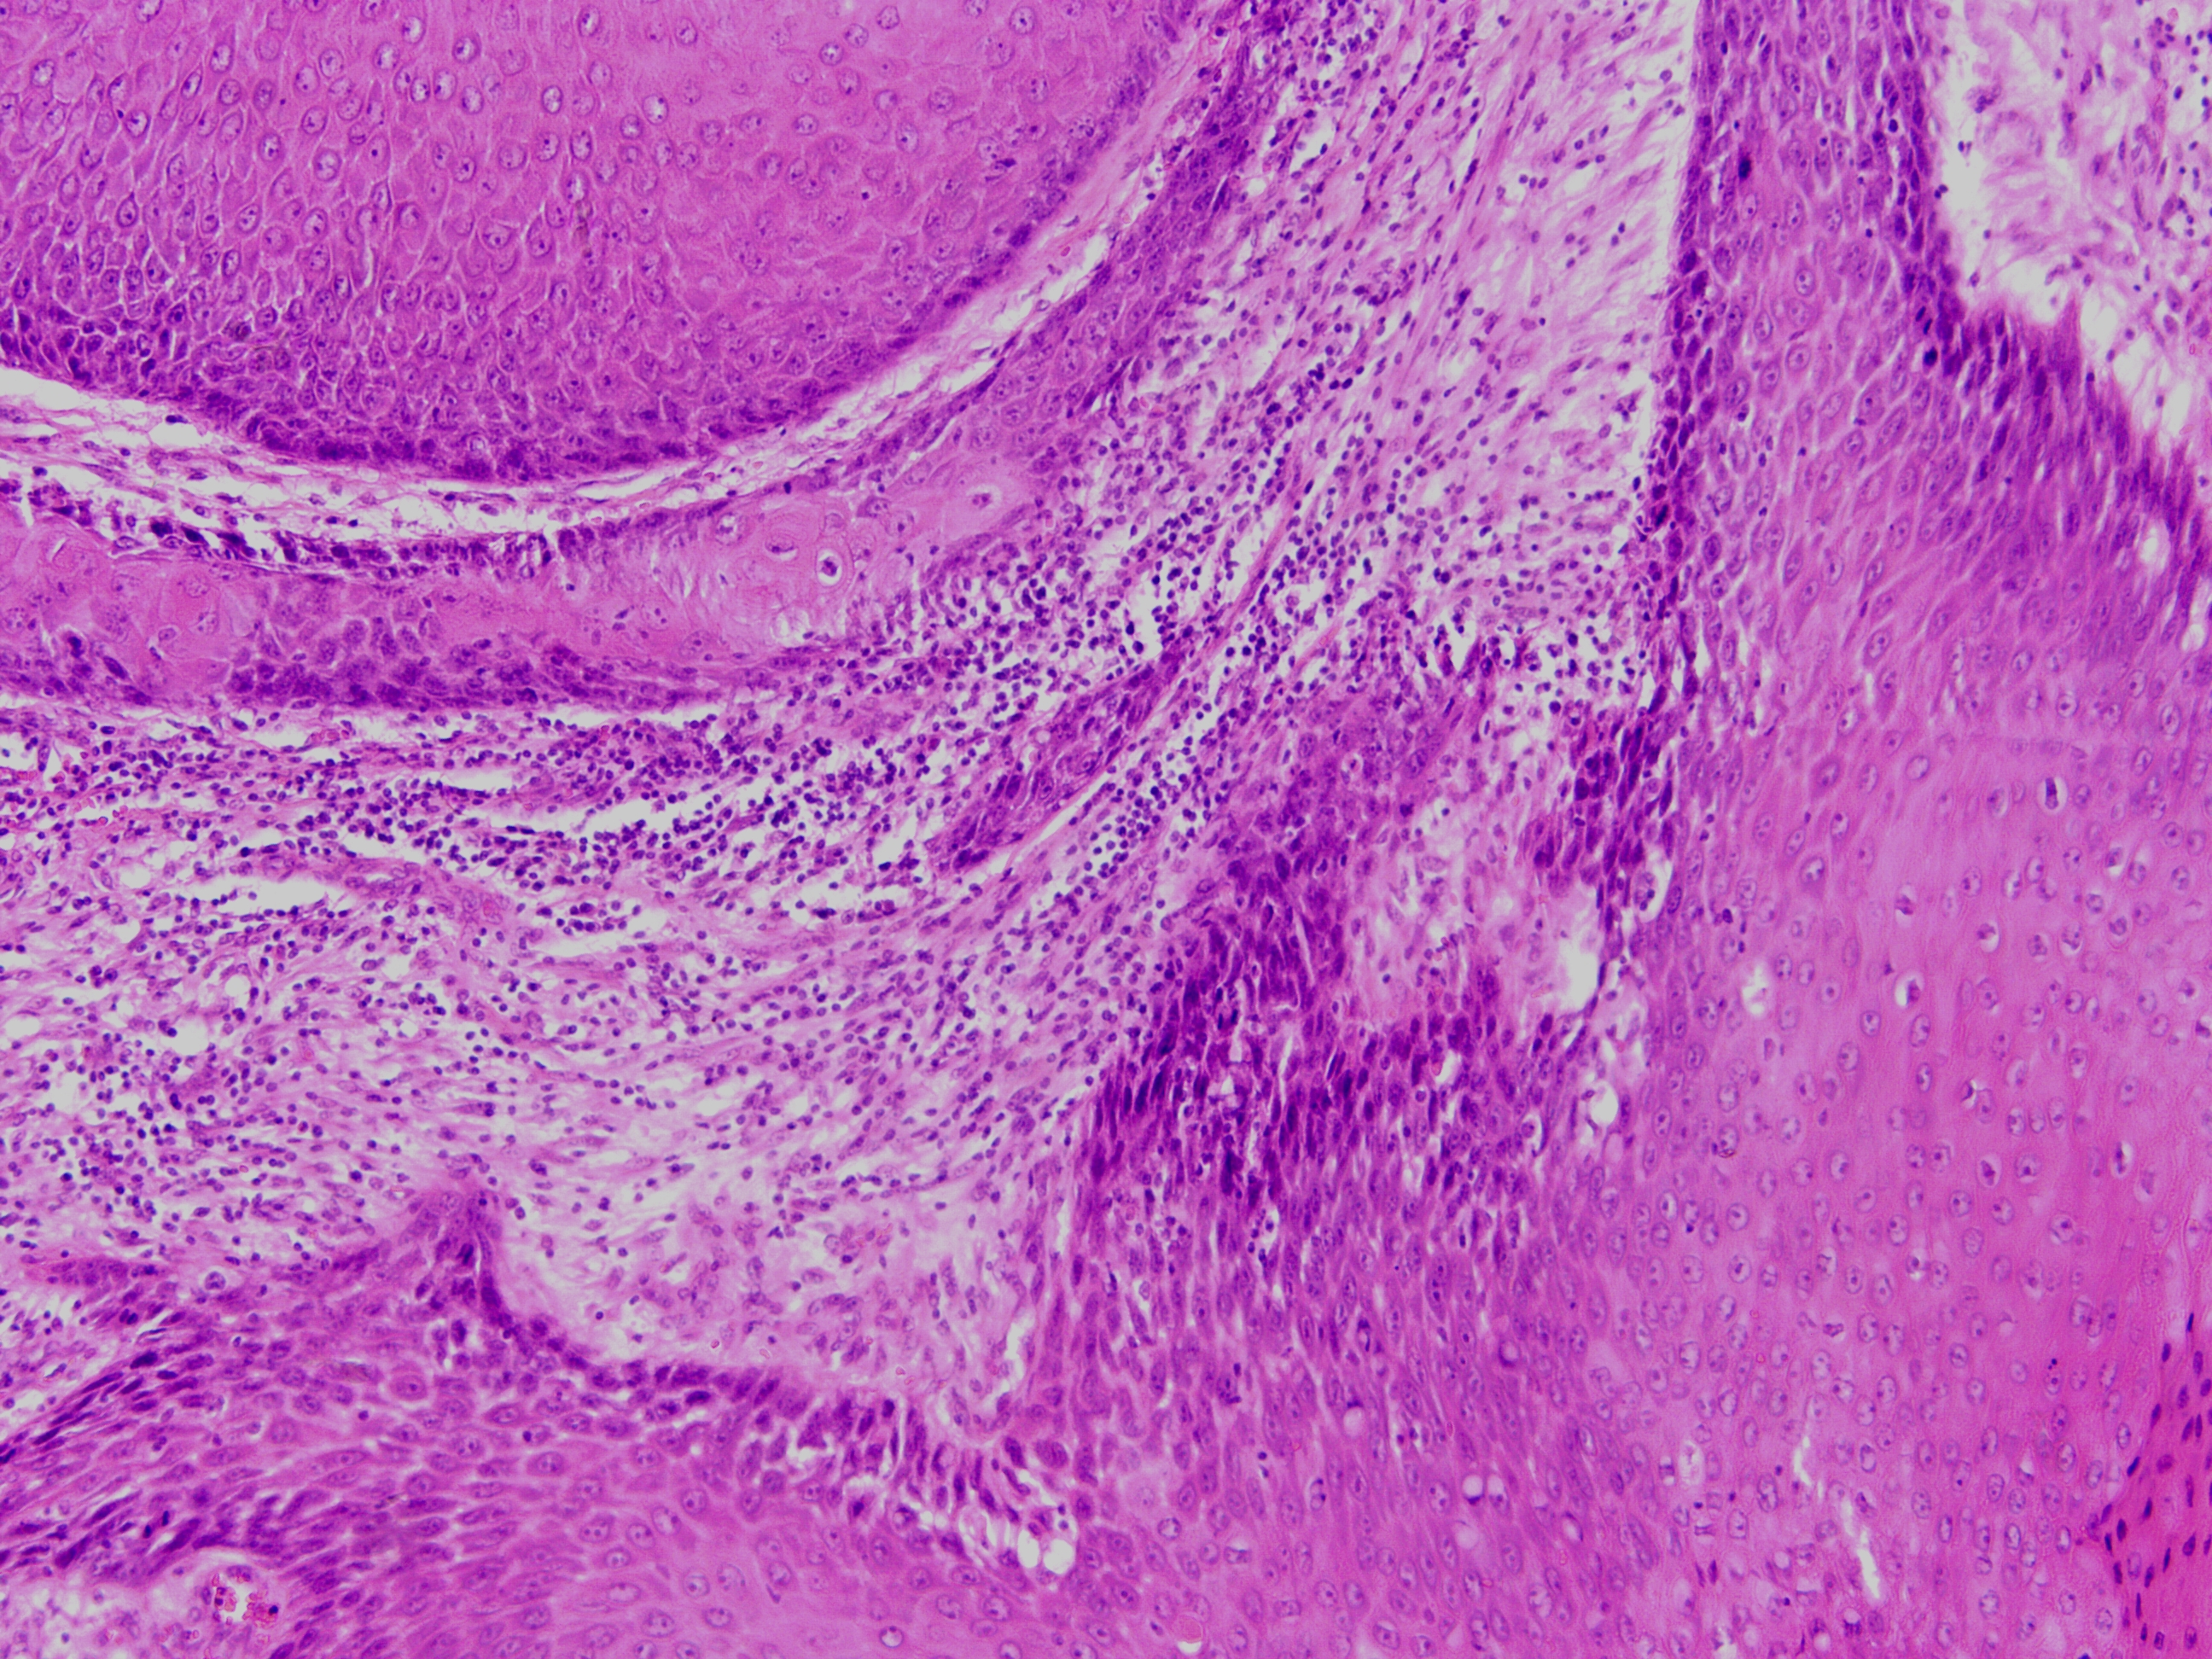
Figure 1. H&E, original magnification x100.
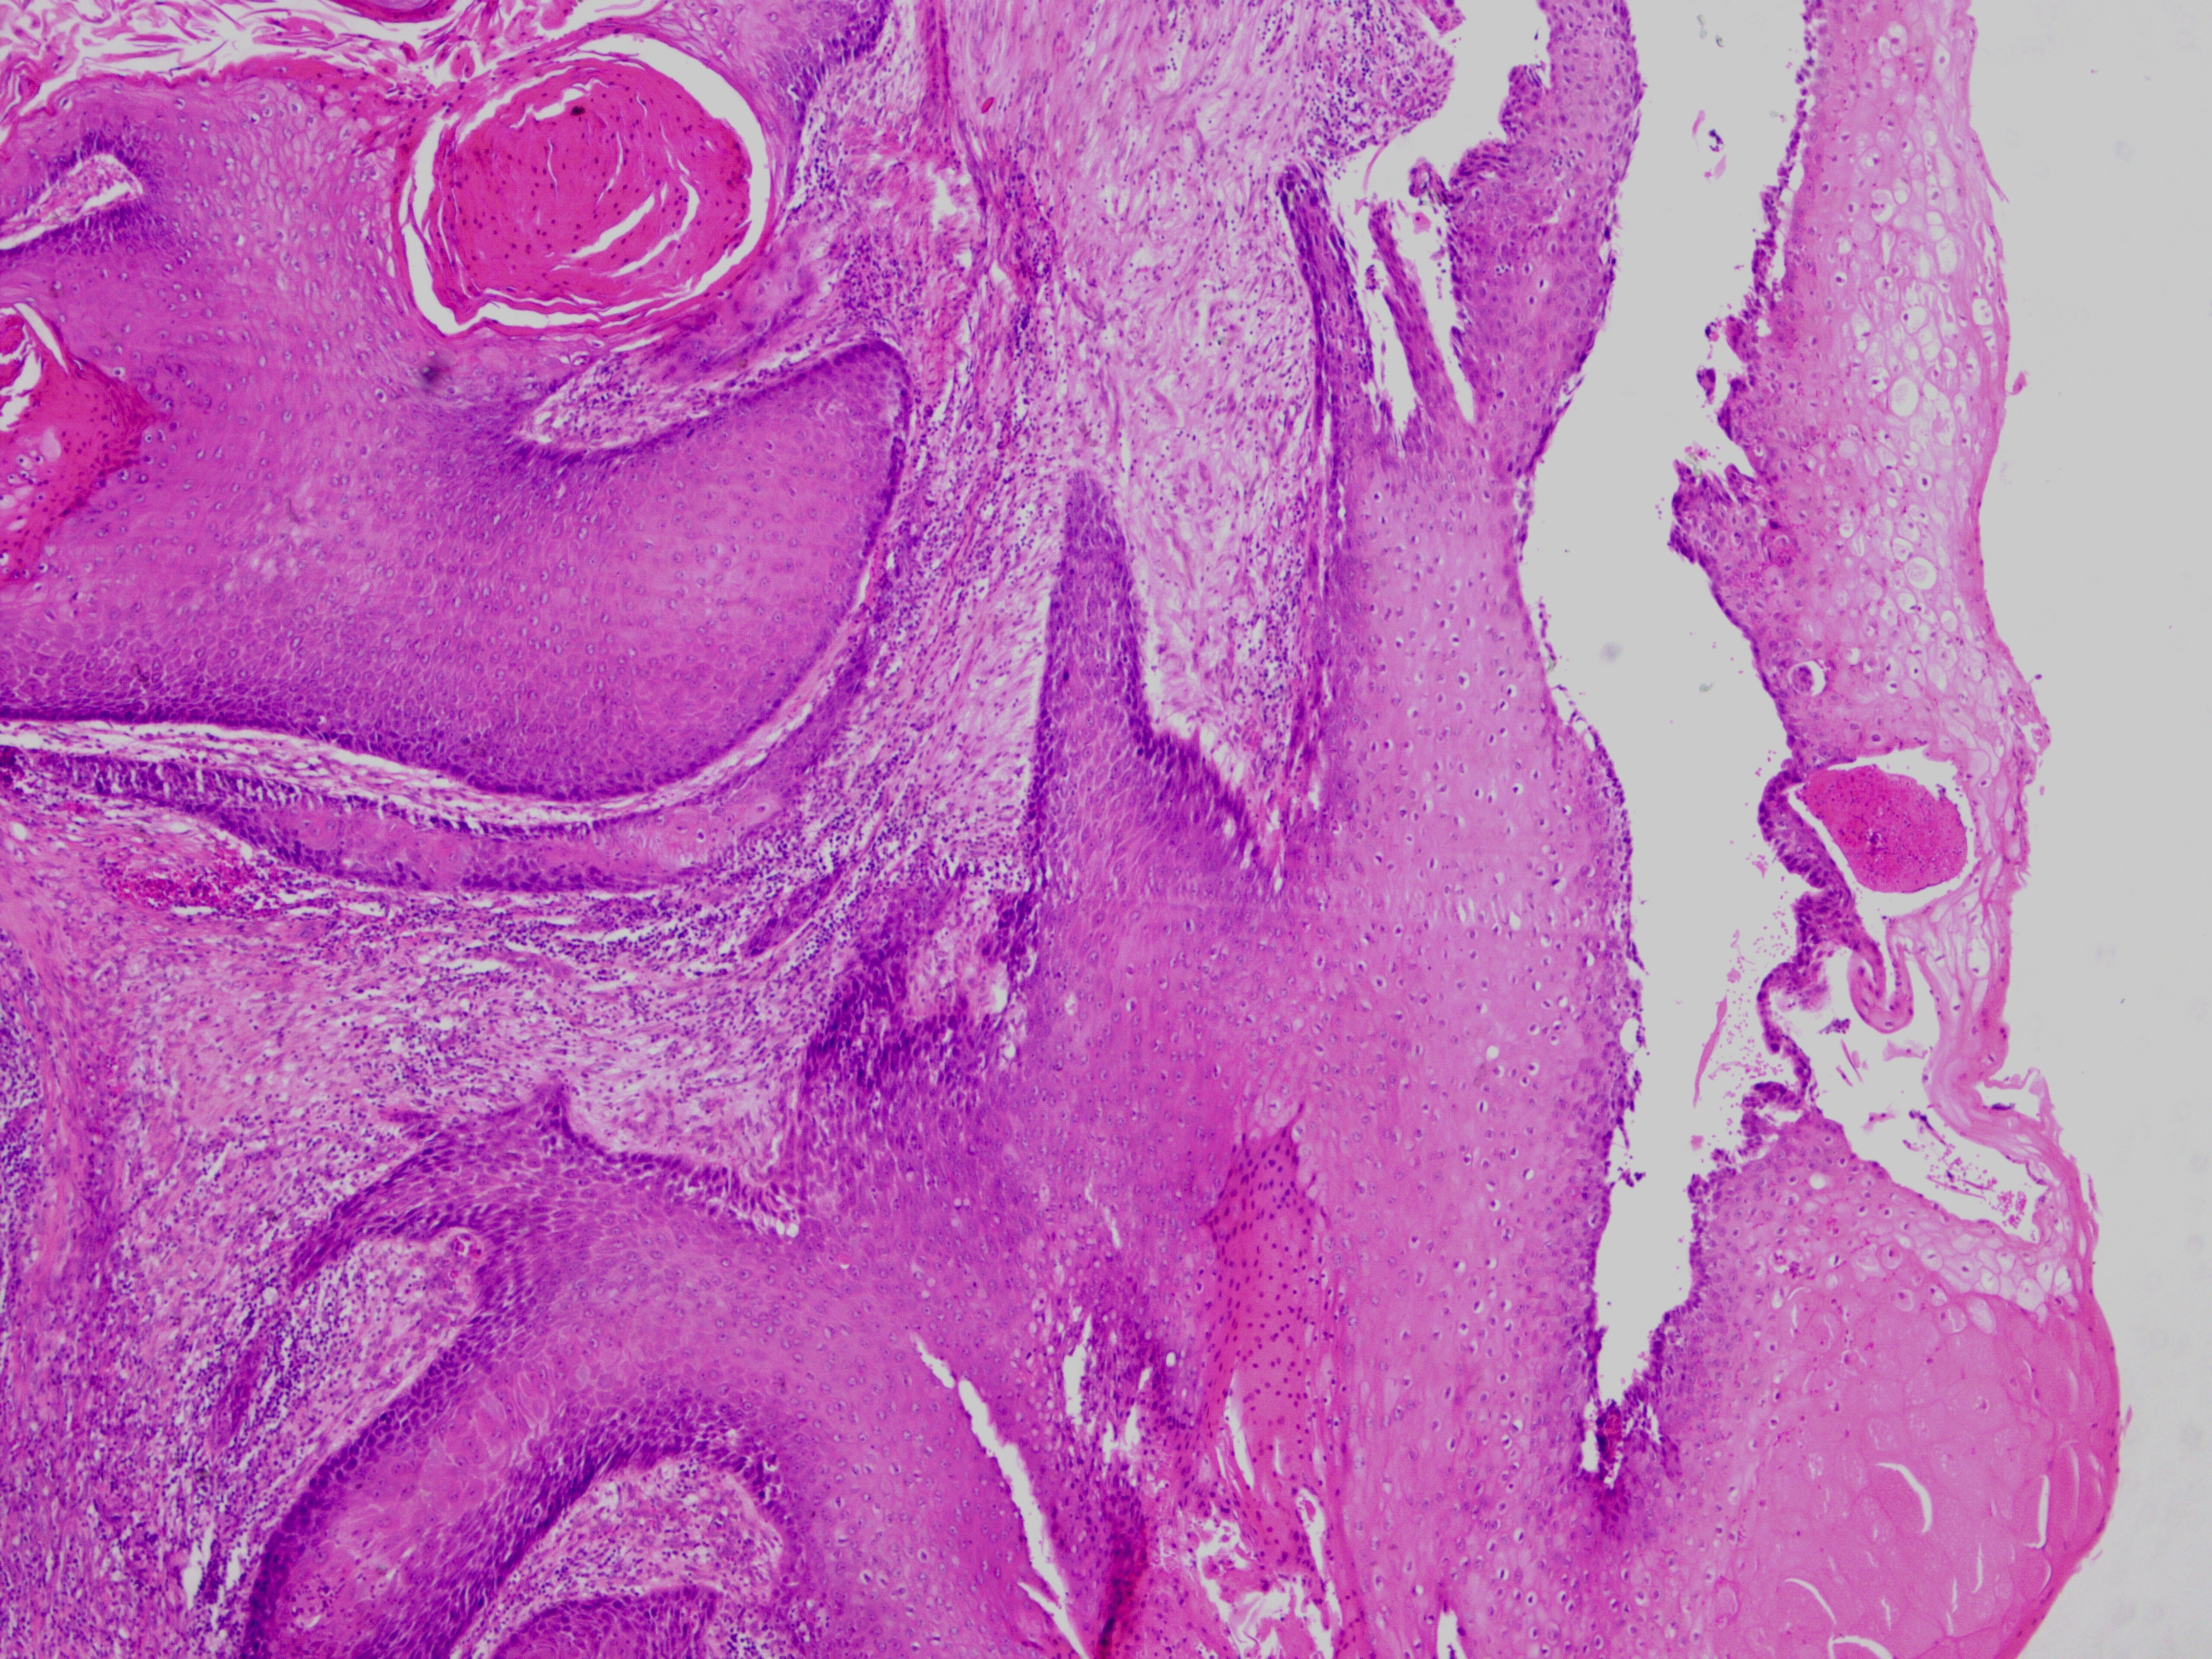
Figure 2. H&E, original magnification x40.
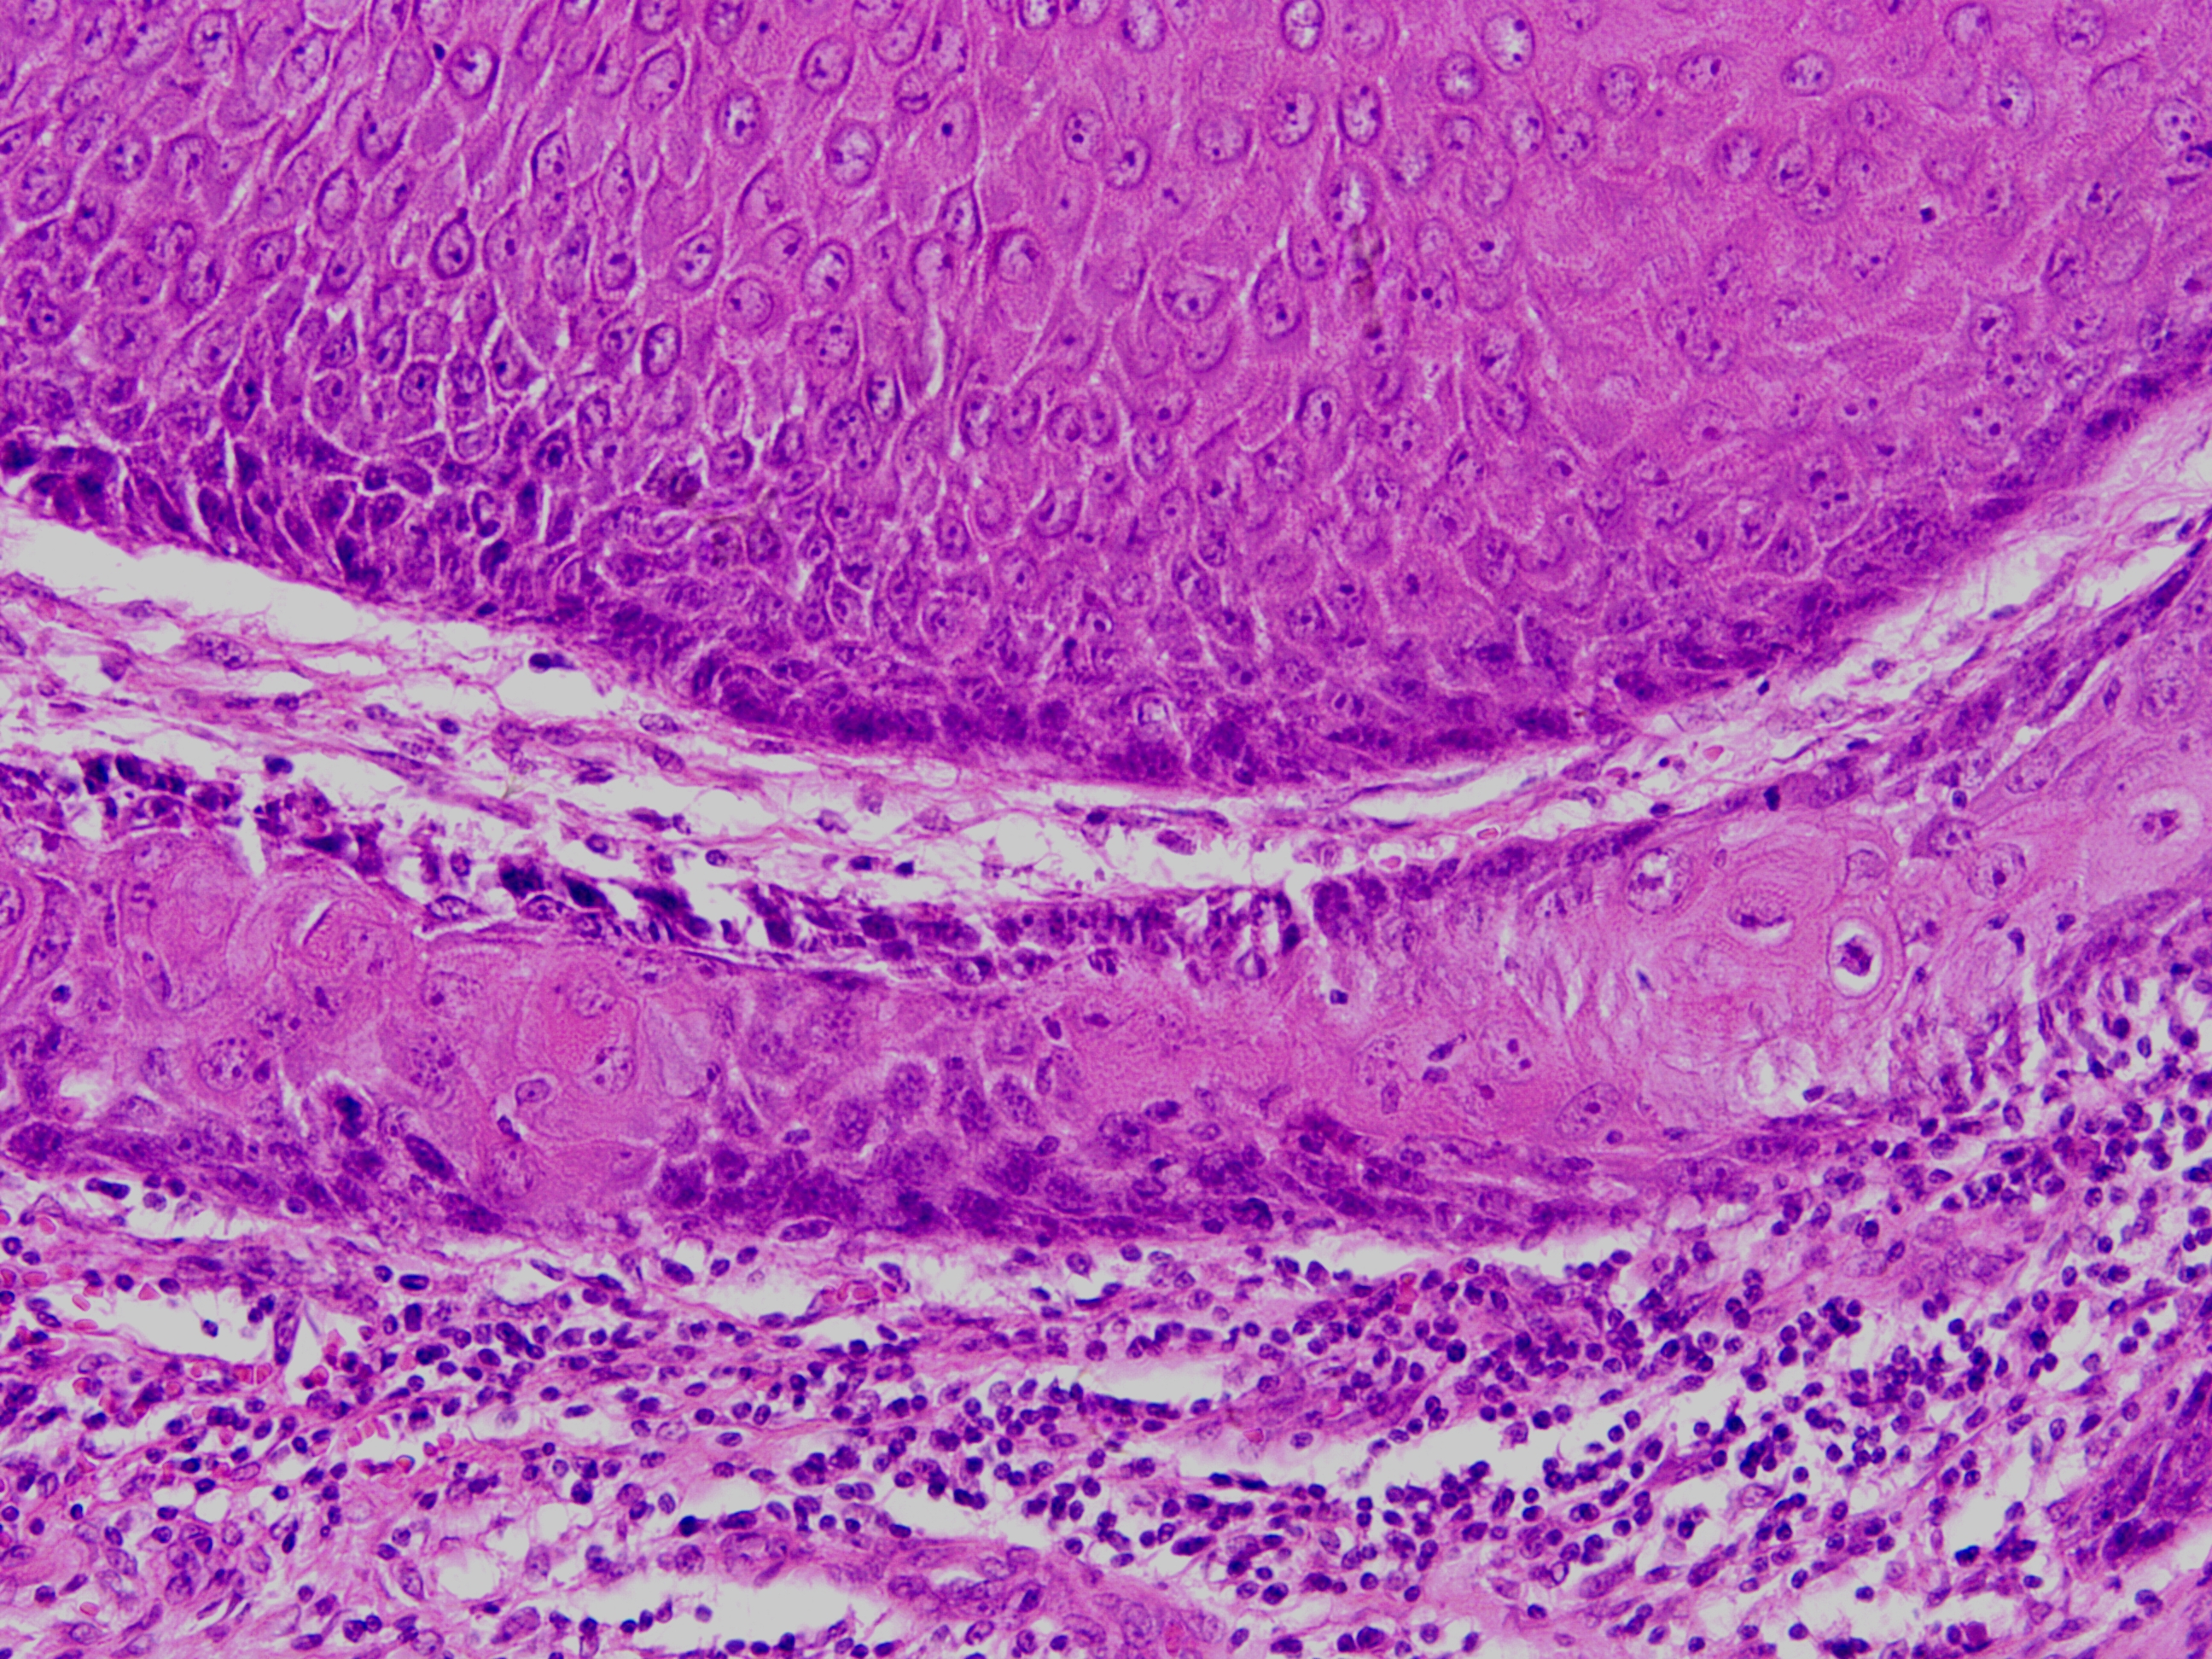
Figure 3. H&E, original magnification x200.
H&E-stained tissue from a patient who had surgery for a lesion of the gingiva or jaw. The photos show the lesion.
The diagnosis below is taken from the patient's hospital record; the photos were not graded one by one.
The recorded diagnosis is well differentiated squamous cell carcinoma (G1).